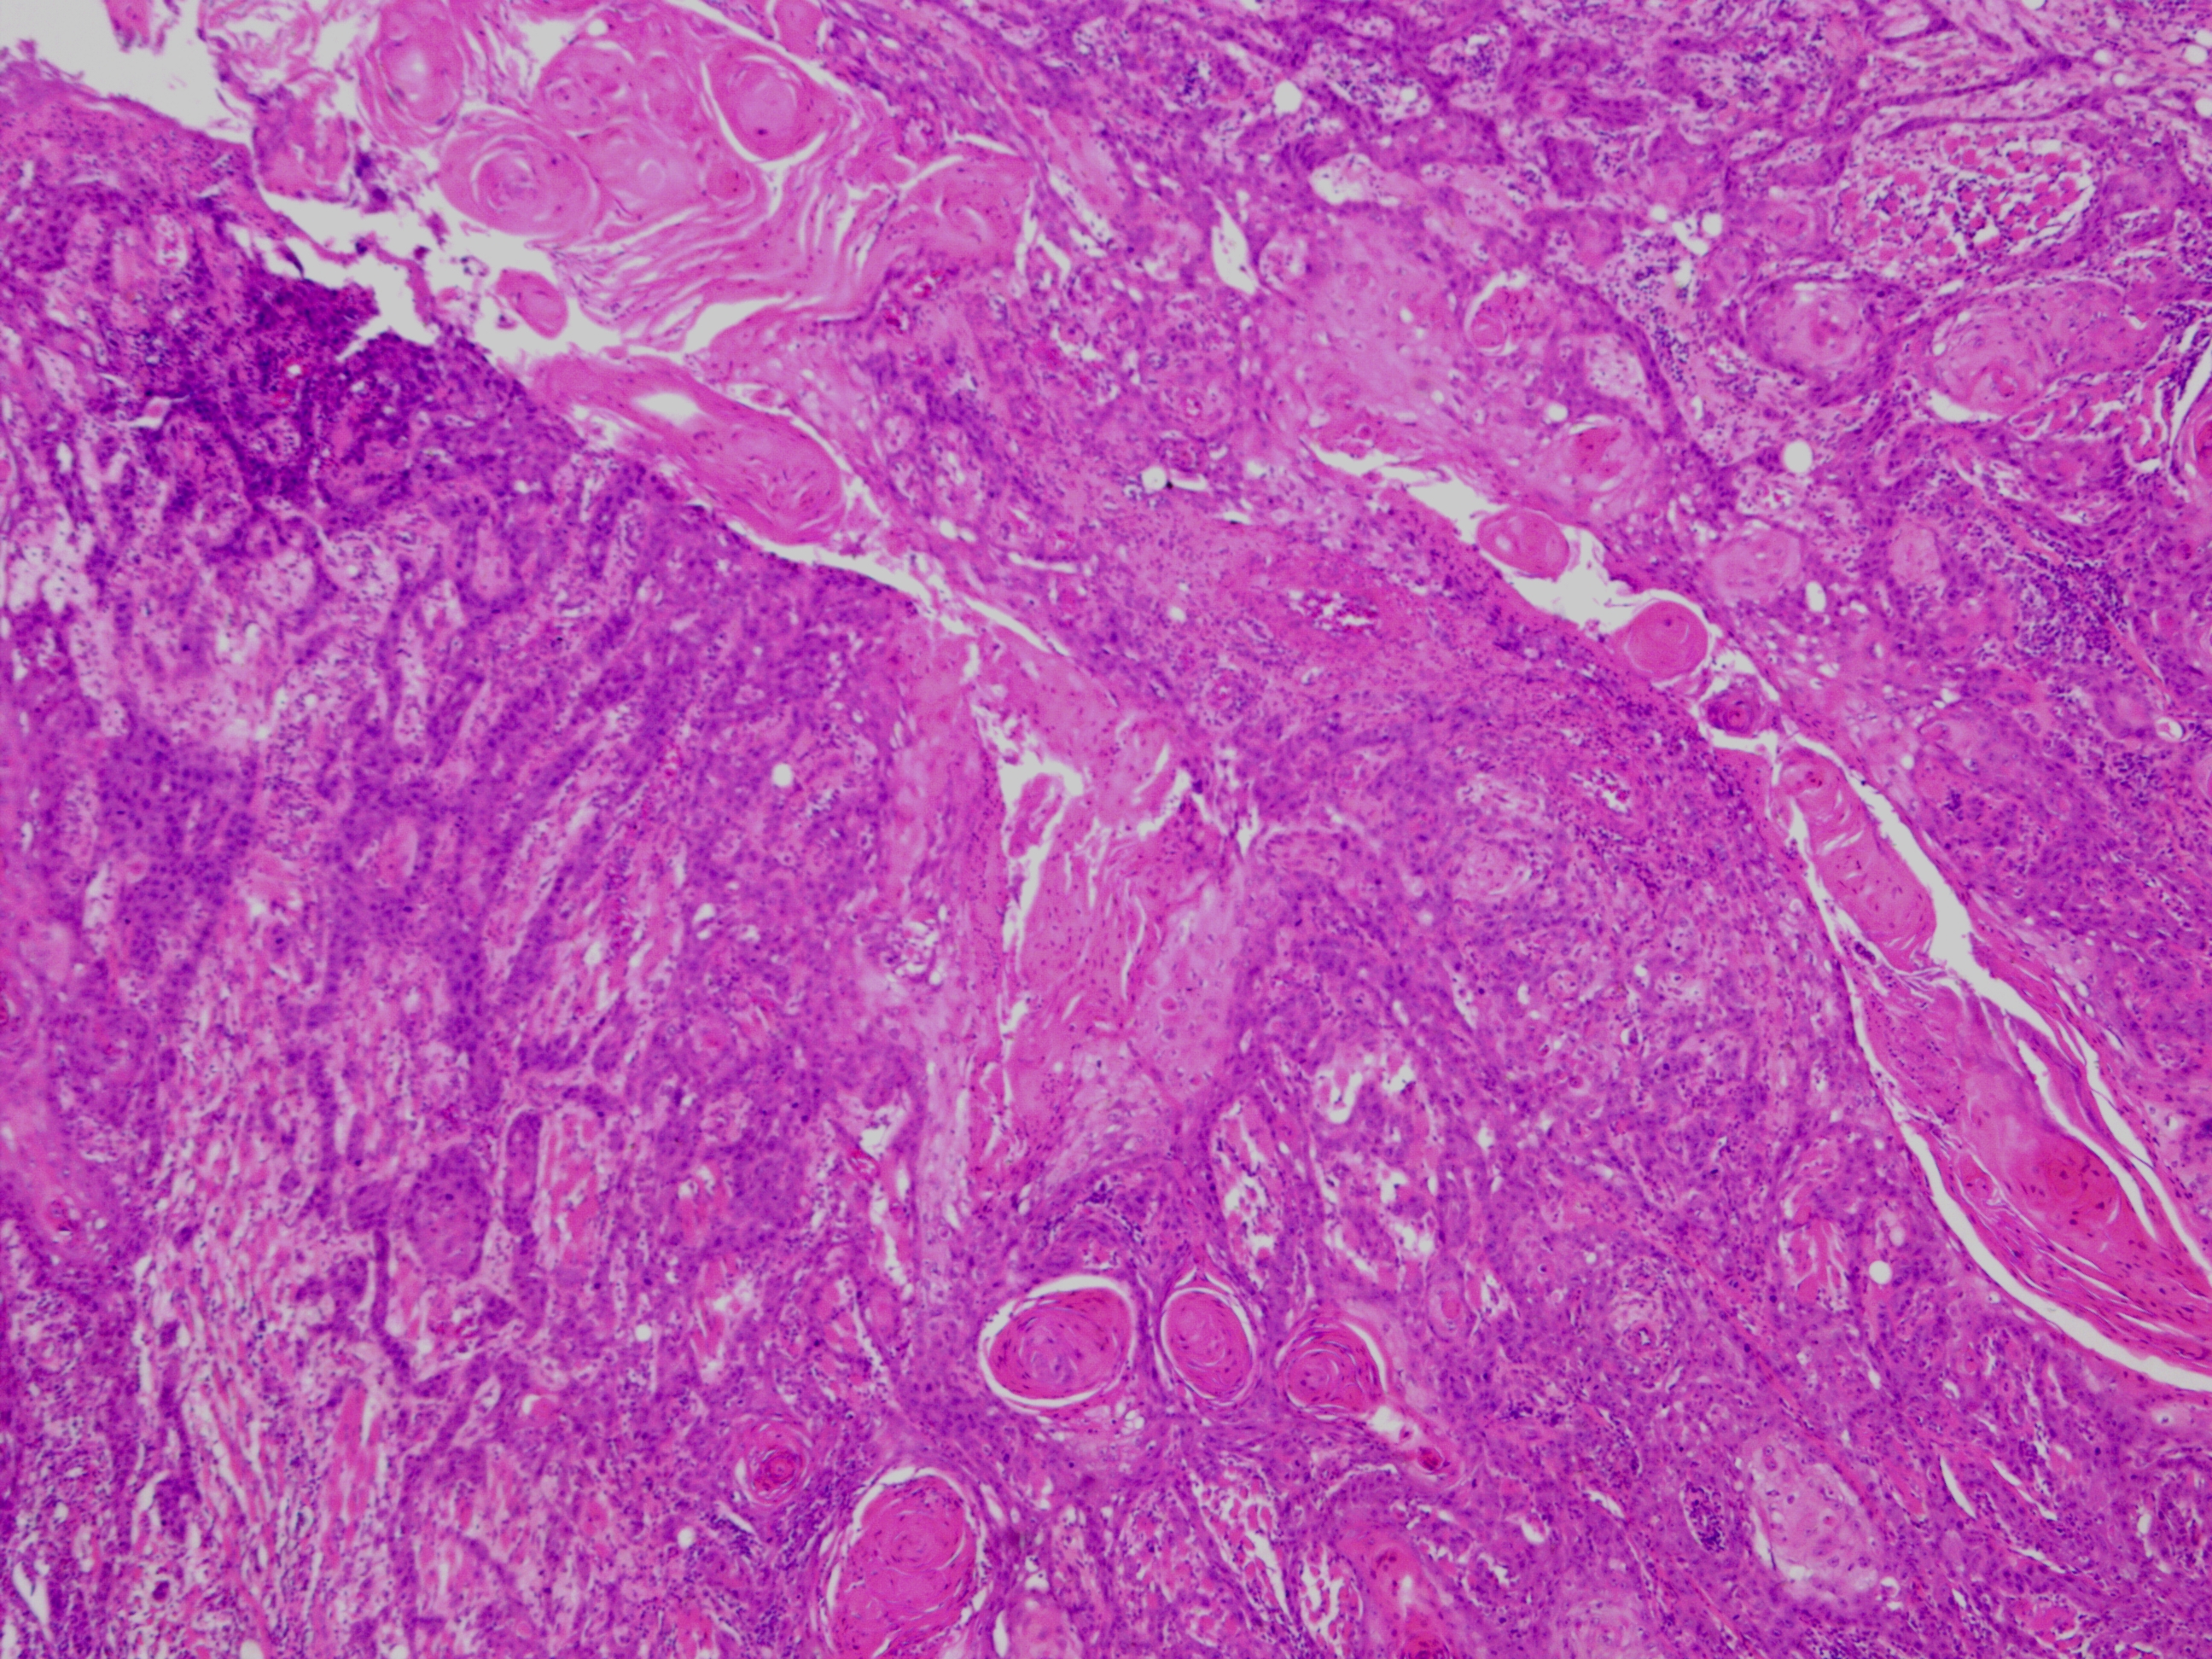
Image 1: H&E stain, ×40.
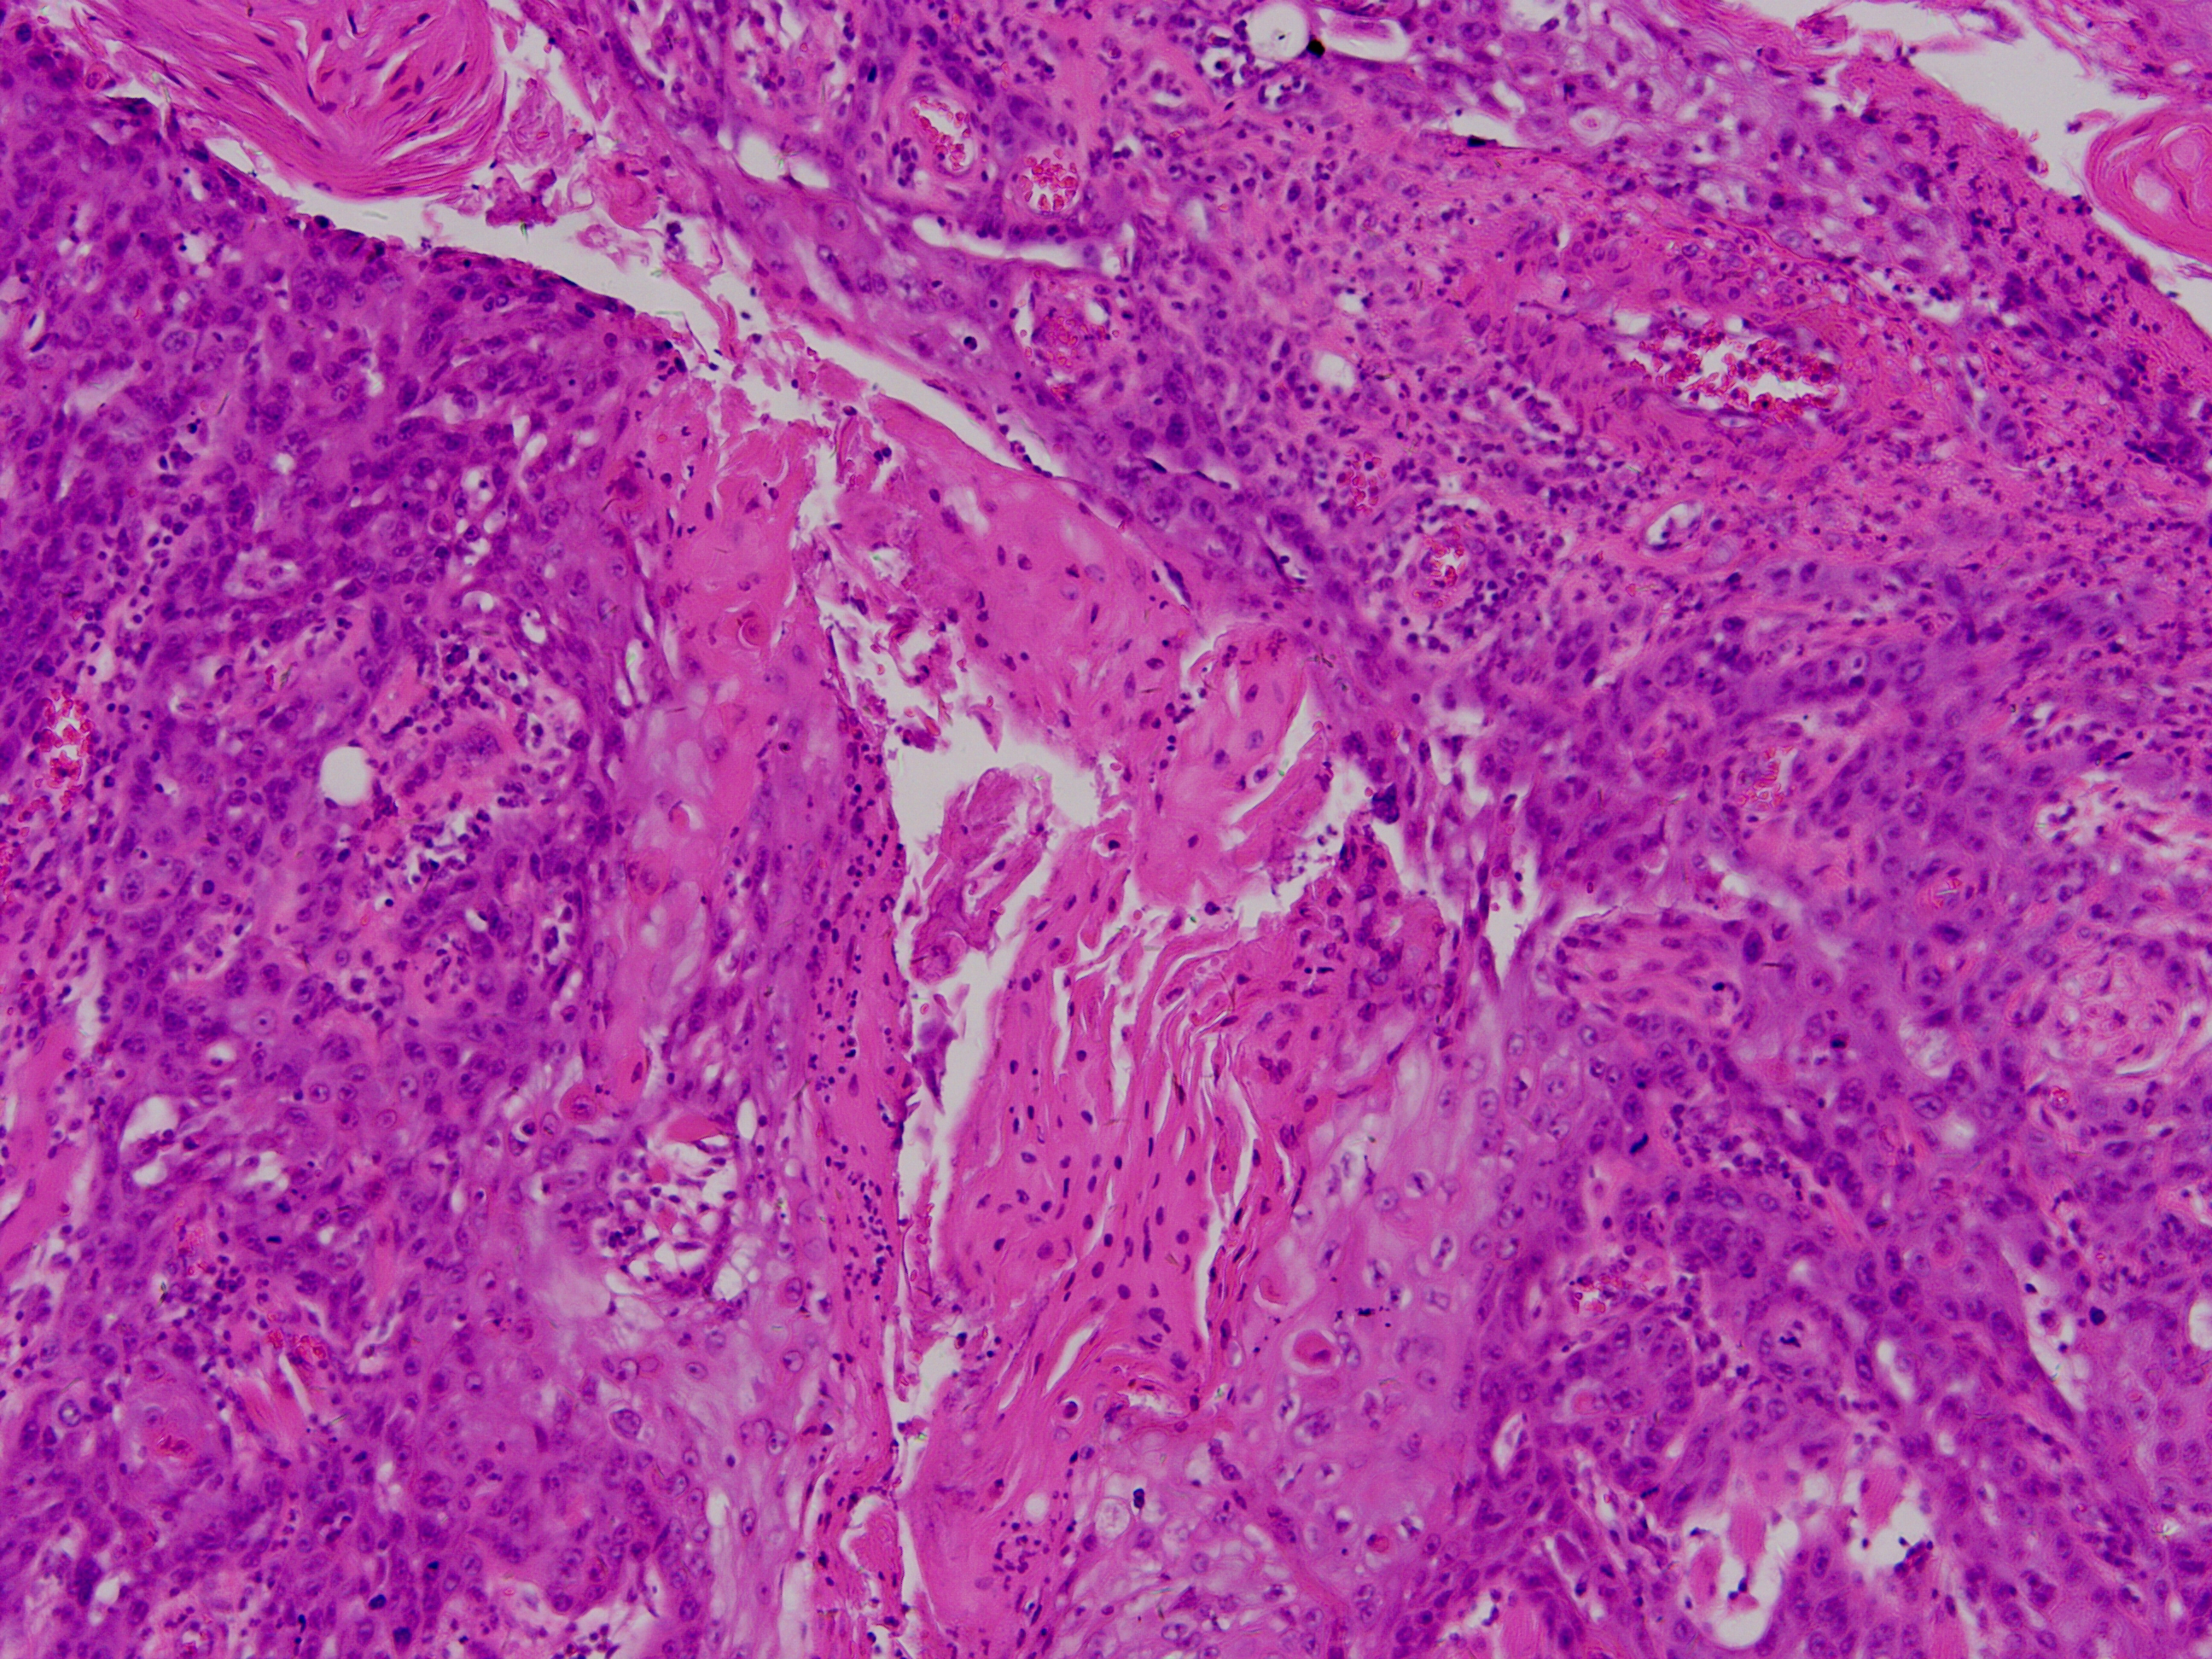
Image 2: H&E stain, ×100.
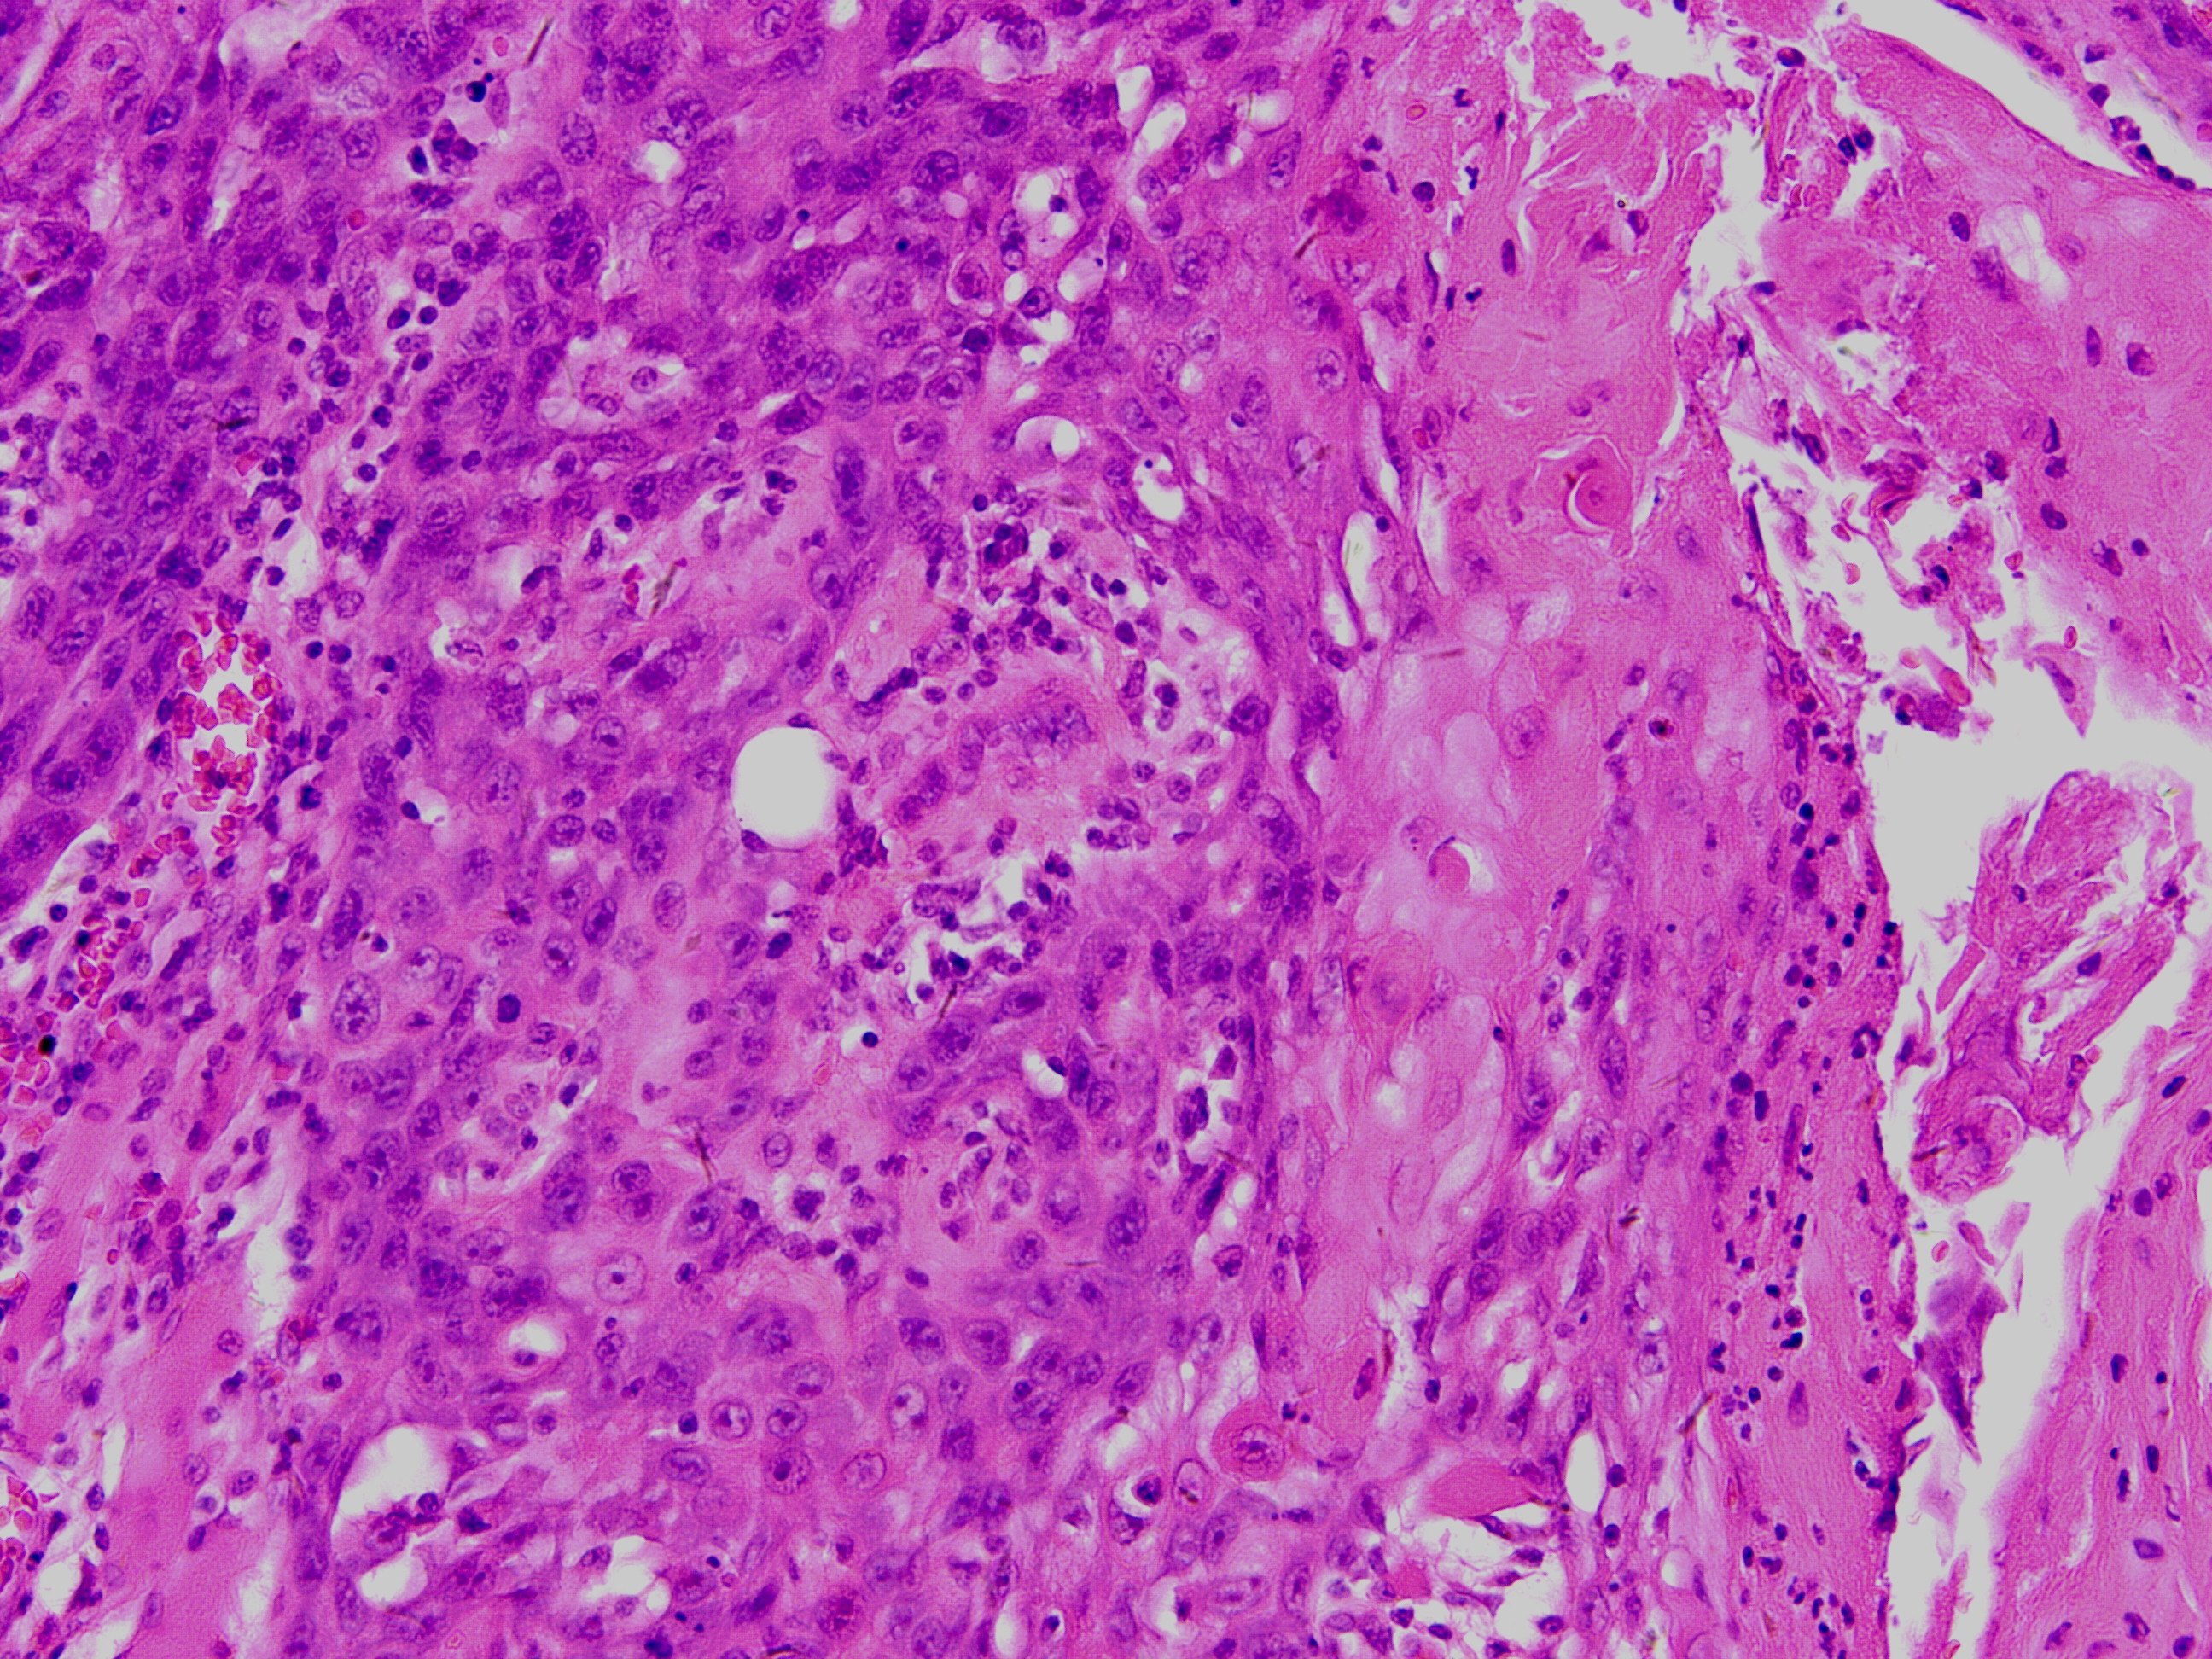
Image 3: H&E stain, ×200.
Formalin-fixed, paraffin-embedded tissue from the floor of the mouth, stained with H&E; three microscope photos from the central part of the tumor.
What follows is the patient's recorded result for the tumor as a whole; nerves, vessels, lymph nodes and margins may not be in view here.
Pathology gave a diagnosis of well differentiated squamous cell carcinoma of the floor of the mouth. Recorded findings include regional lymph node metastasis. There is no record of vascular invasion or perineural invasion. The record gives the surgical margin as clear of tumor.